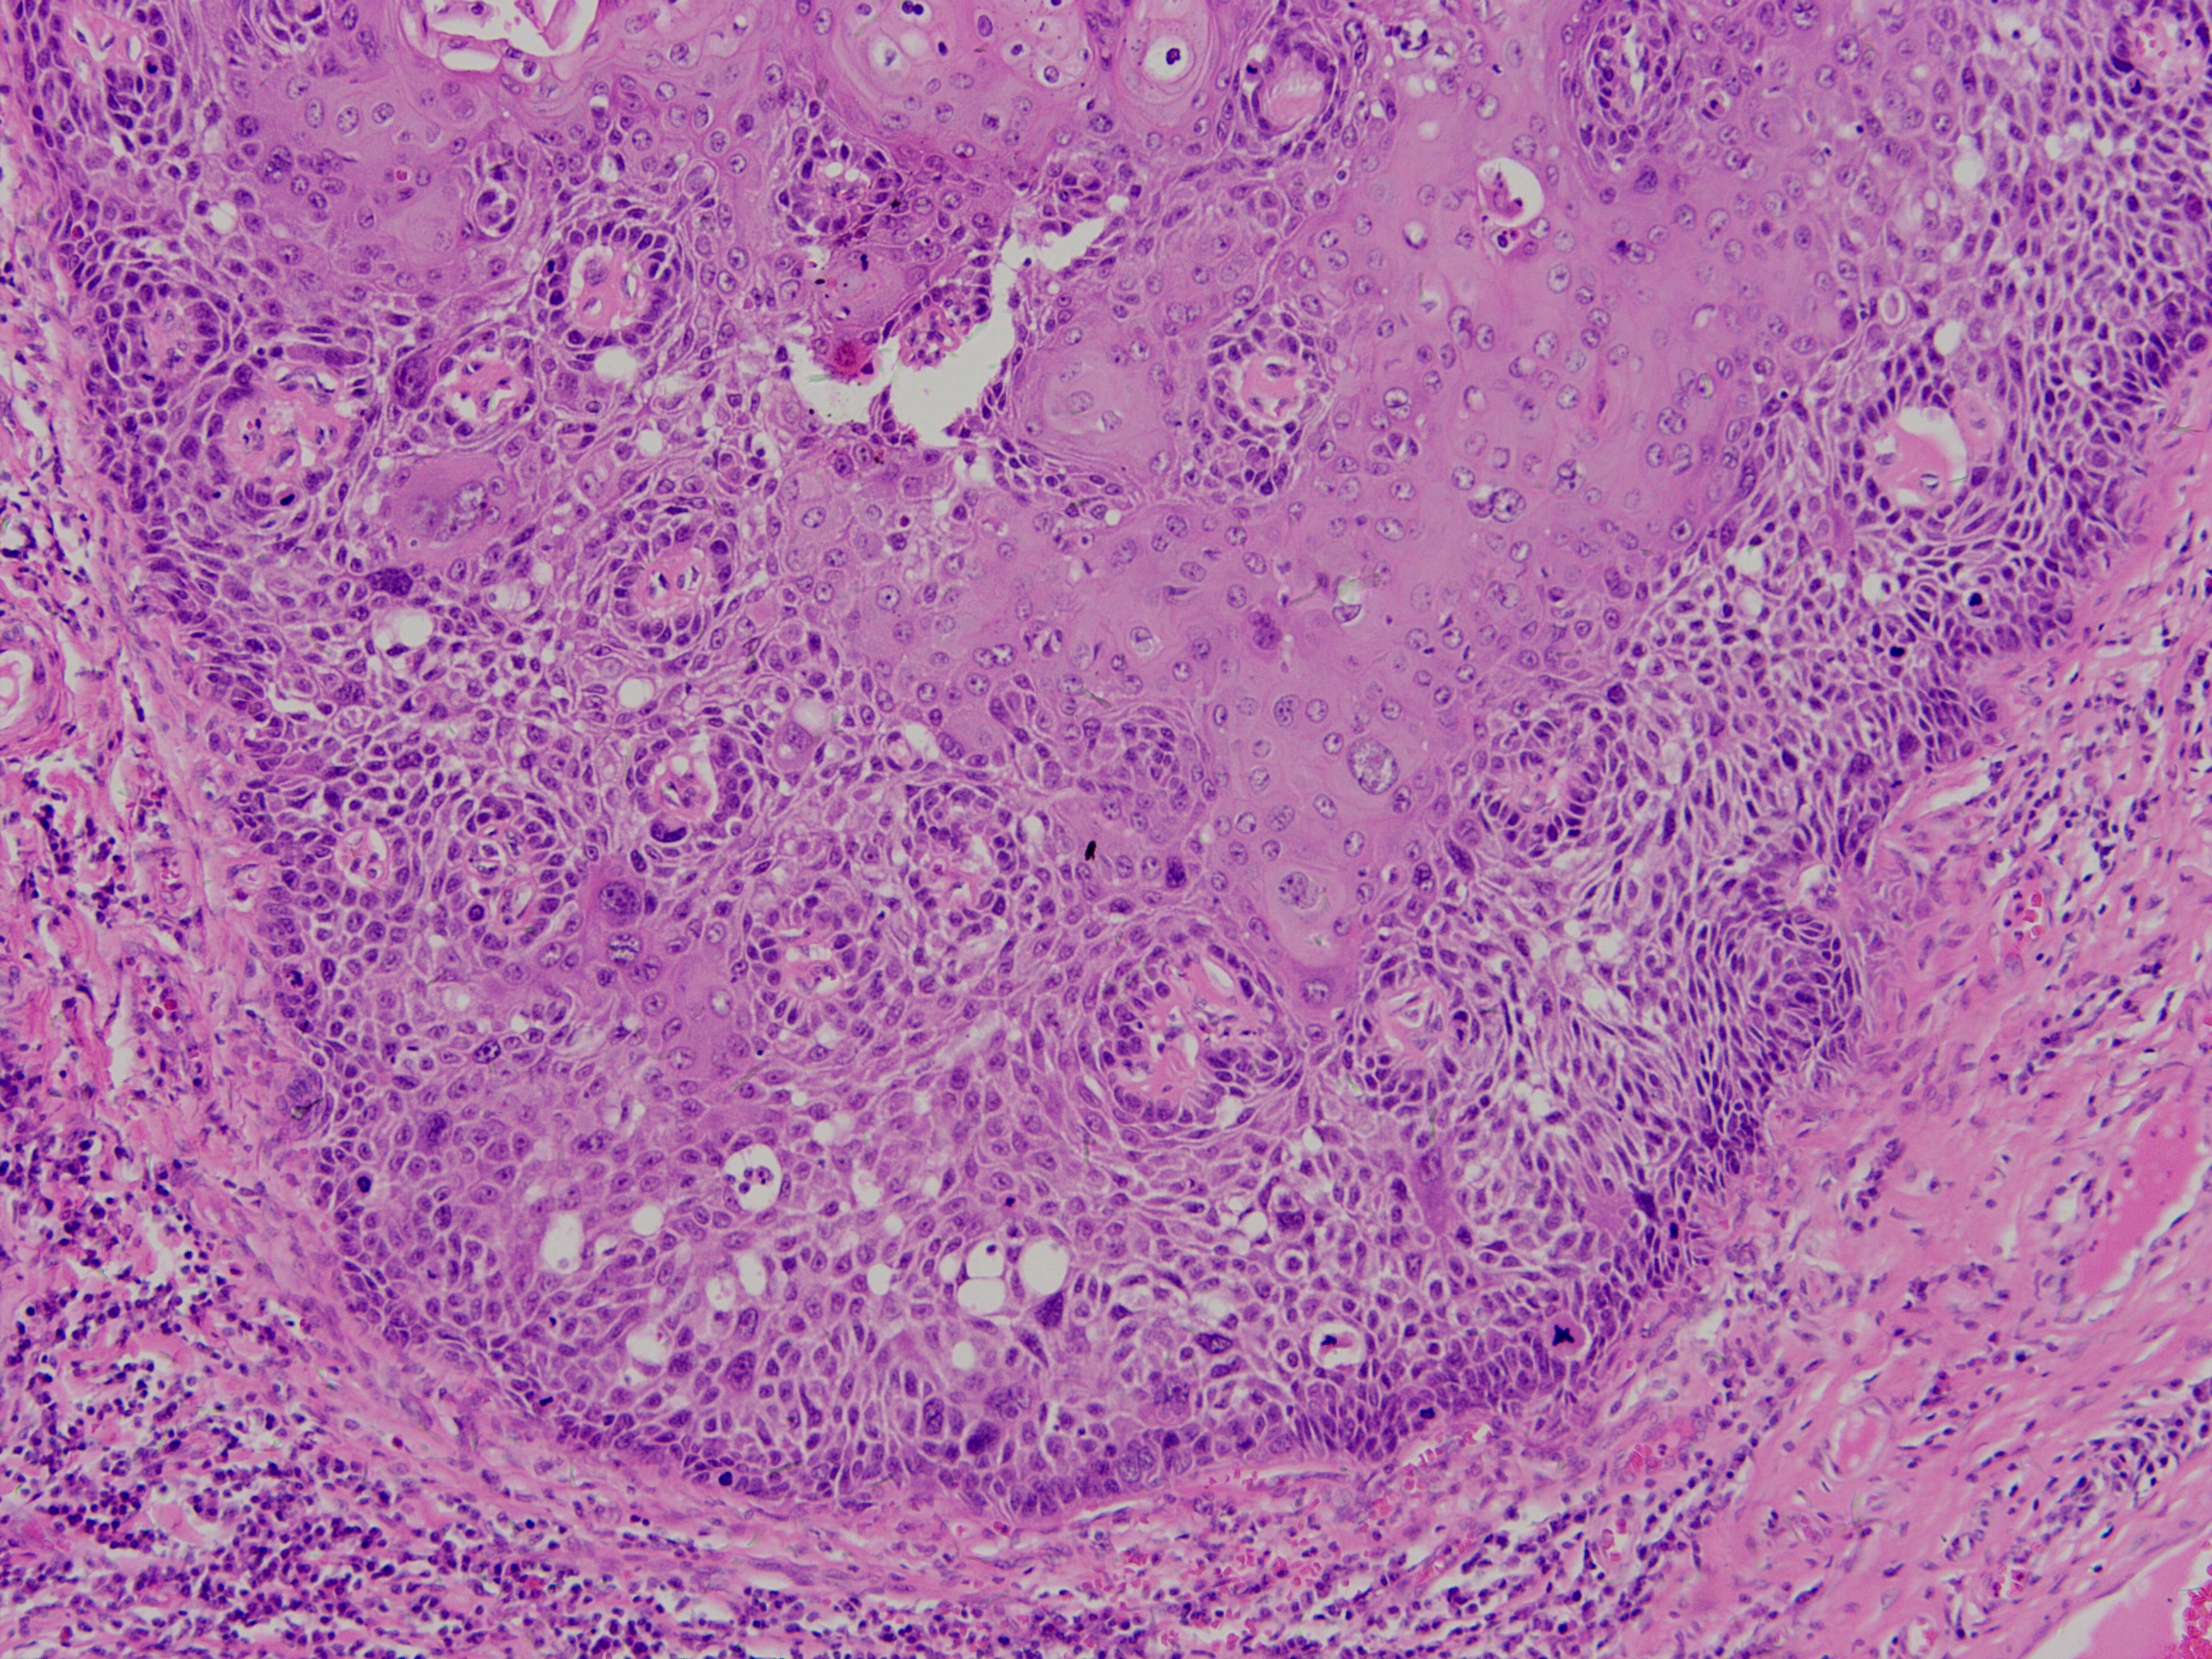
Above: 10x objective.
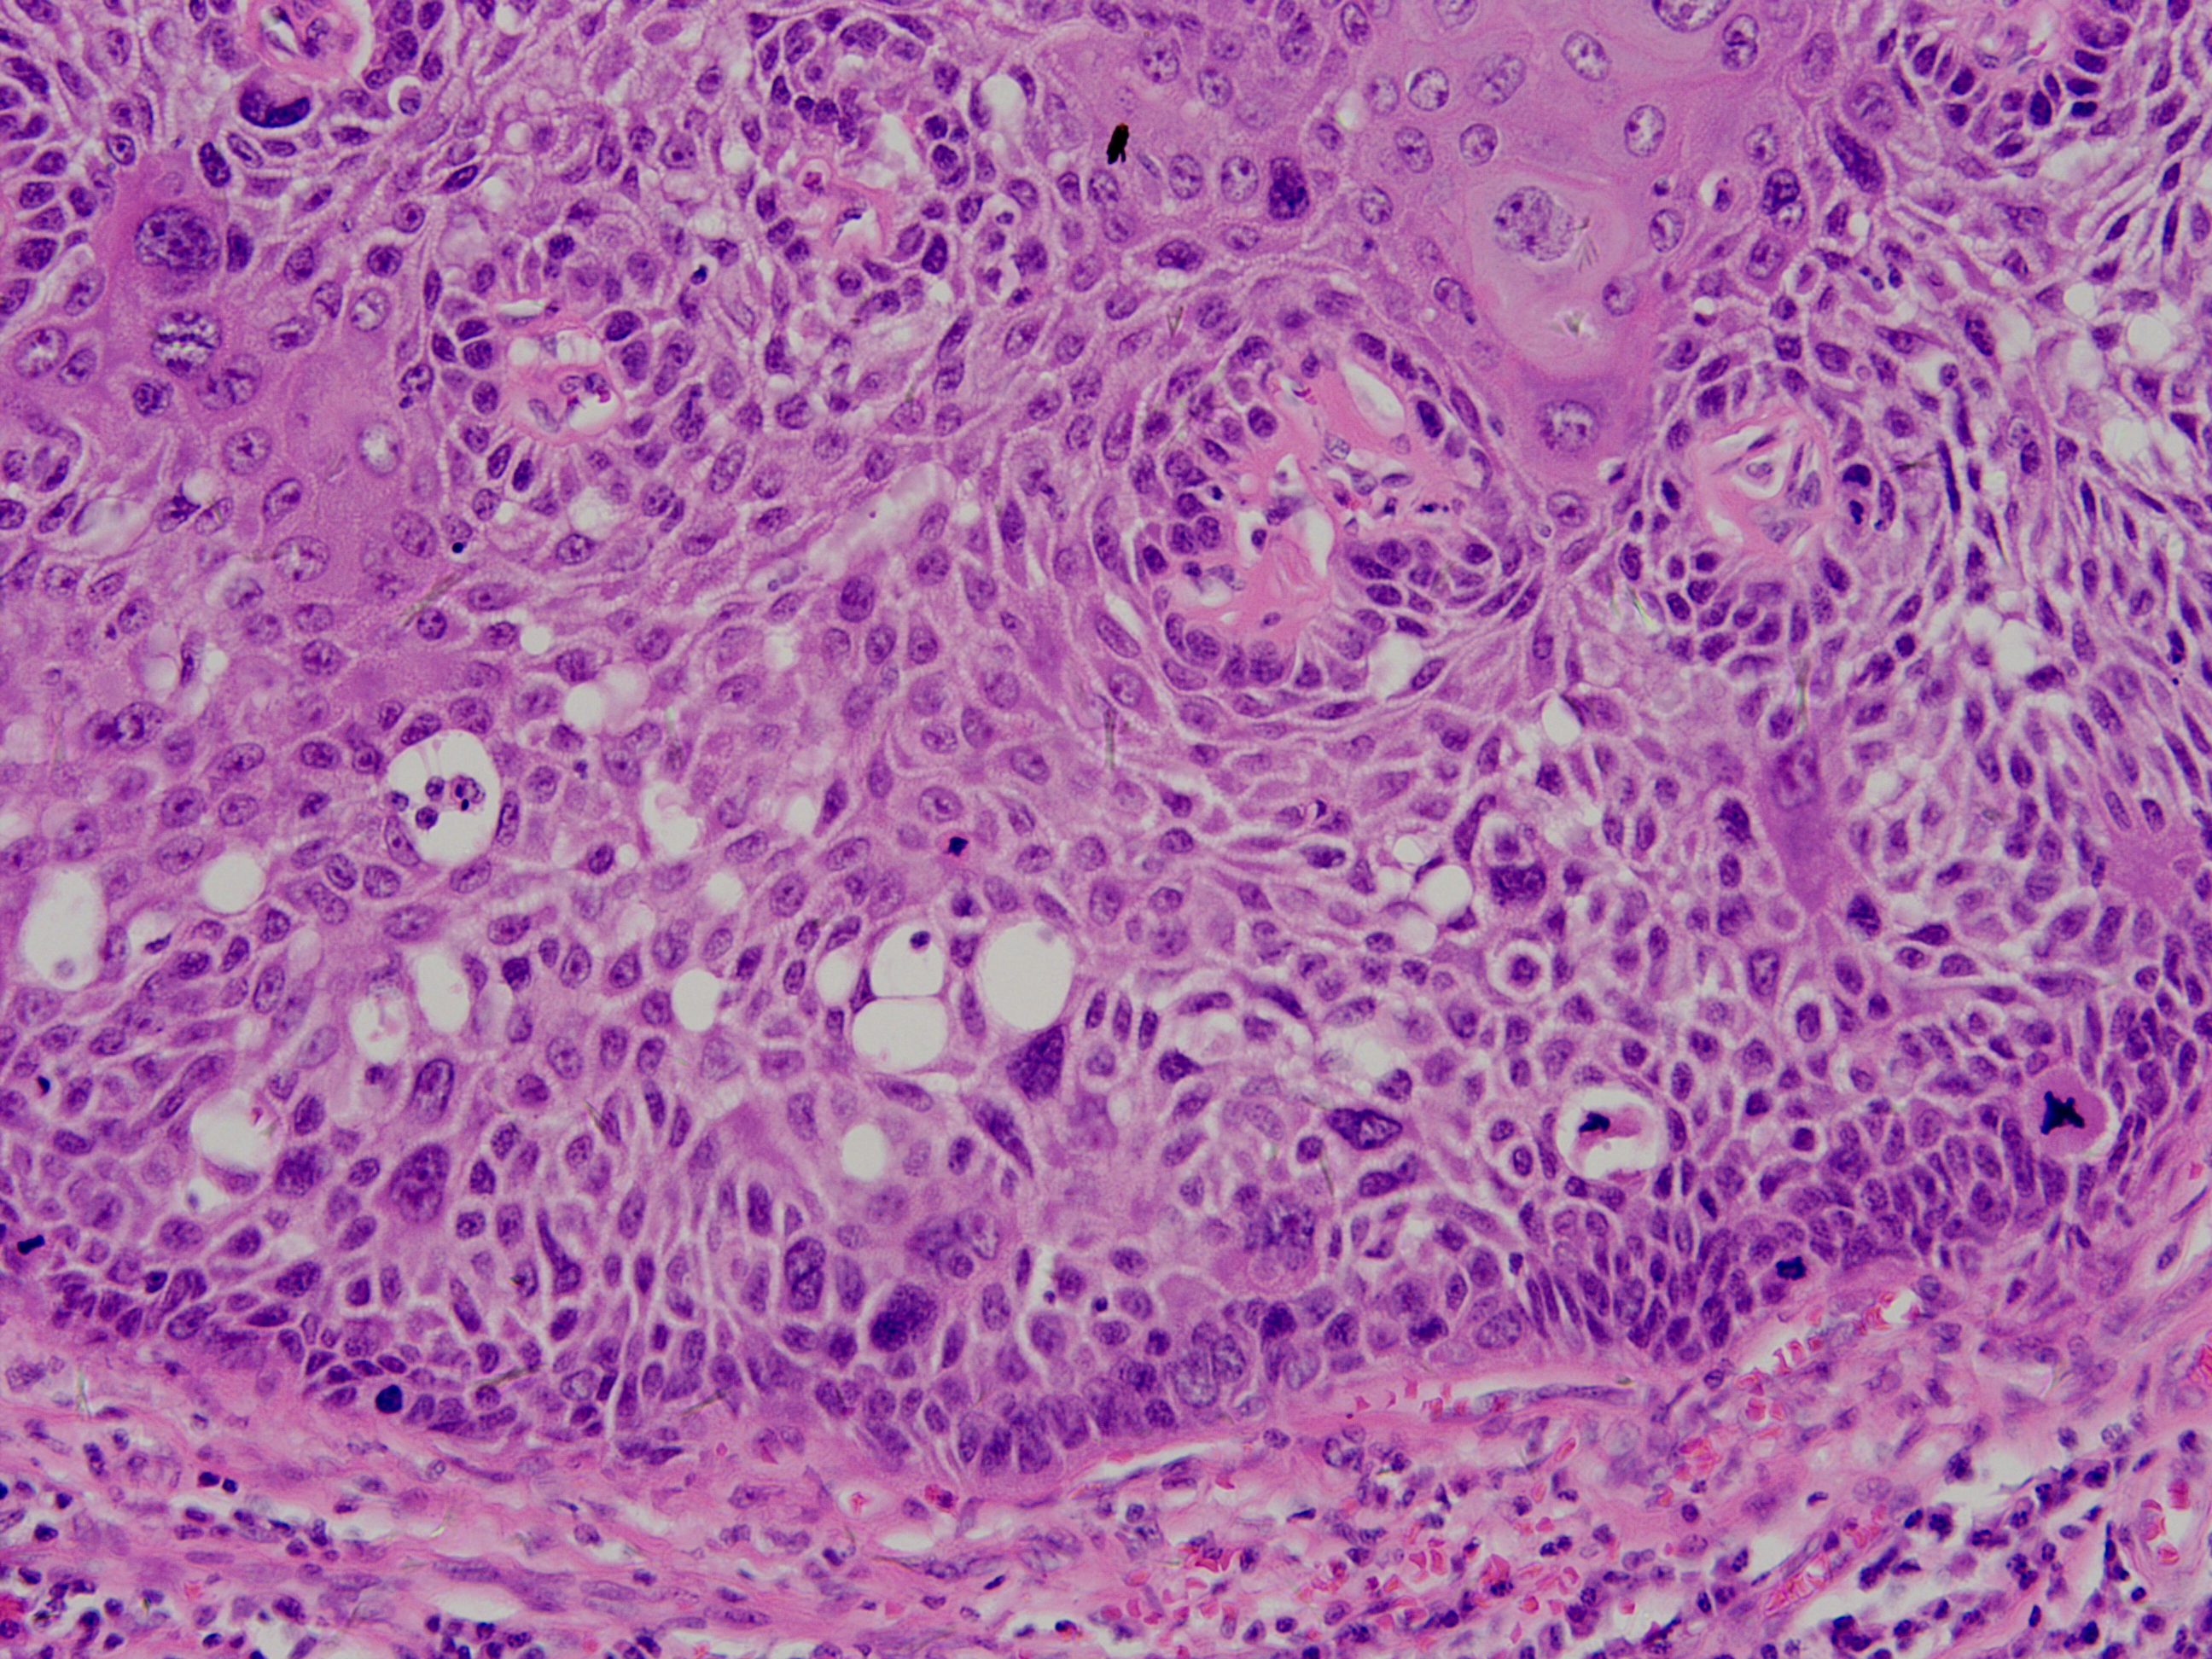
Above: 20x objective.
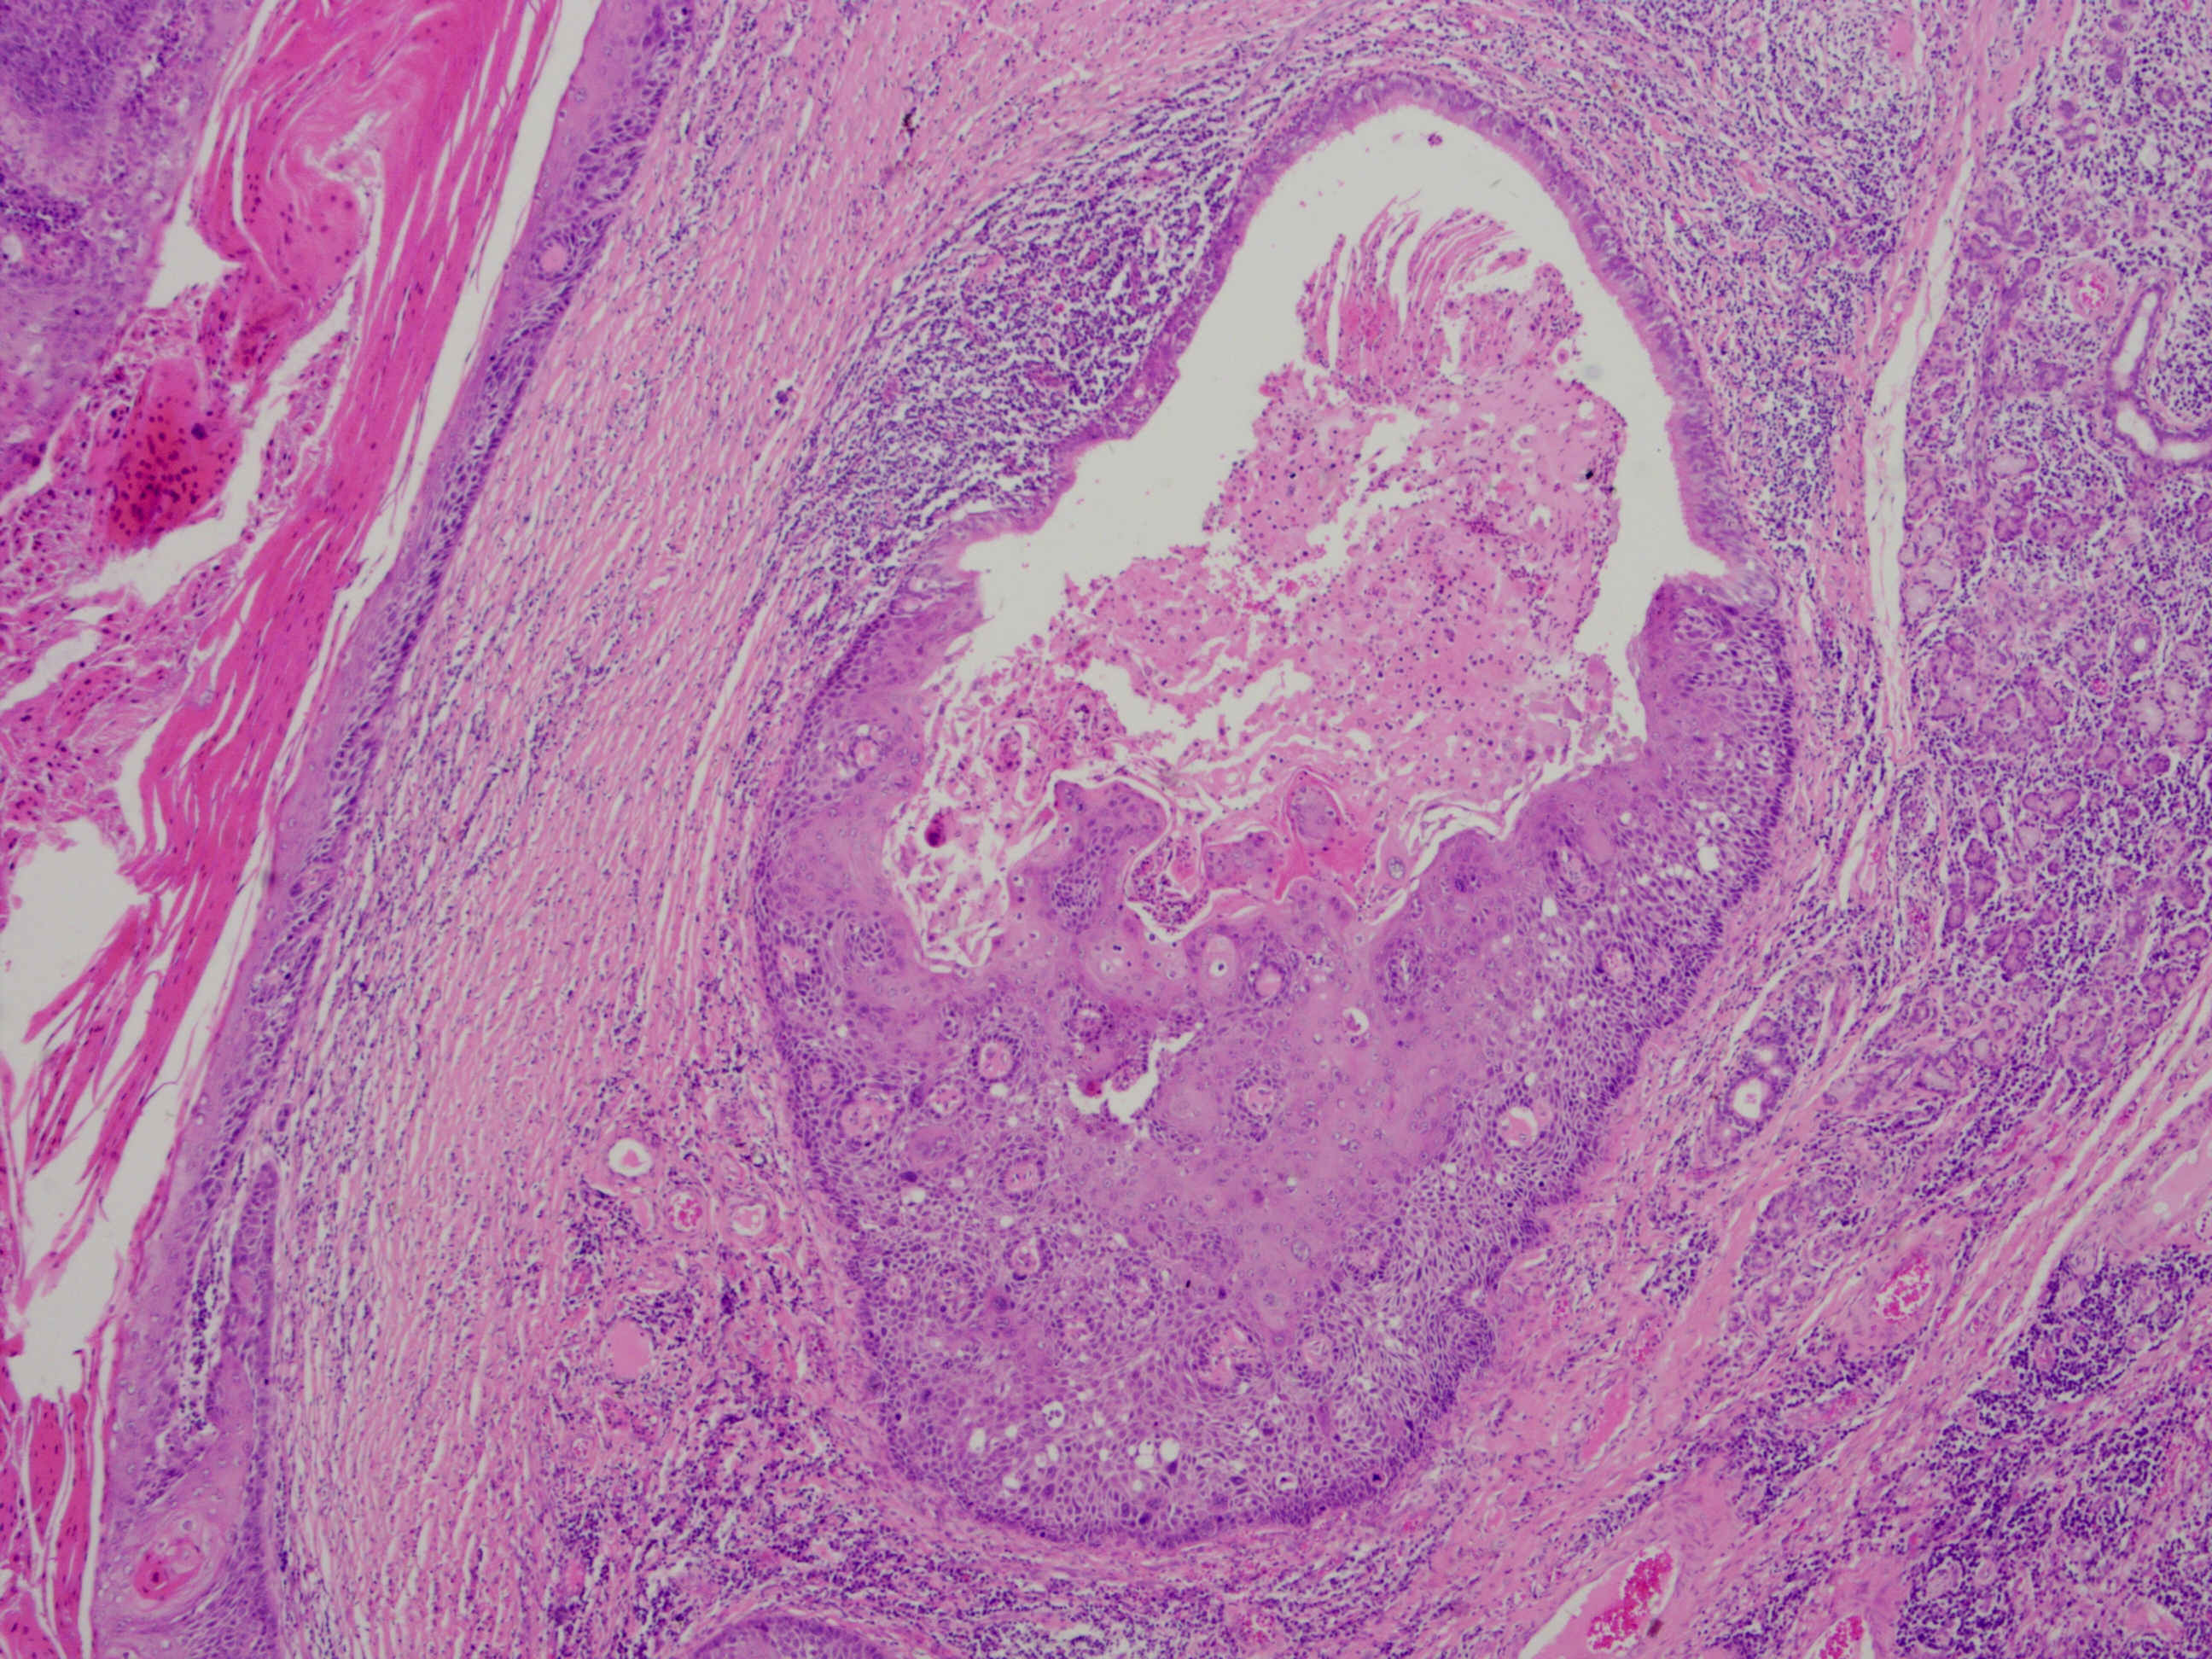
Above: 4x objective.
Paraffin section from the tongue, H&E: three views of one area from the center of the lesion.
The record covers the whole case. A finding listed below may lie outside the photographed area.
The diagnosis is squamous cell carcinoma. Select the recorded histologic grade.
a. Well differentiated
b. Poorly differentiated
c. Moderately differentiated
Moderately differentiated (option c).
No evidence of perineural invasion, intravascular tumor emboli or metastasis to head and neck lymph nodes is recorded. The resection margin was recorded as negative.